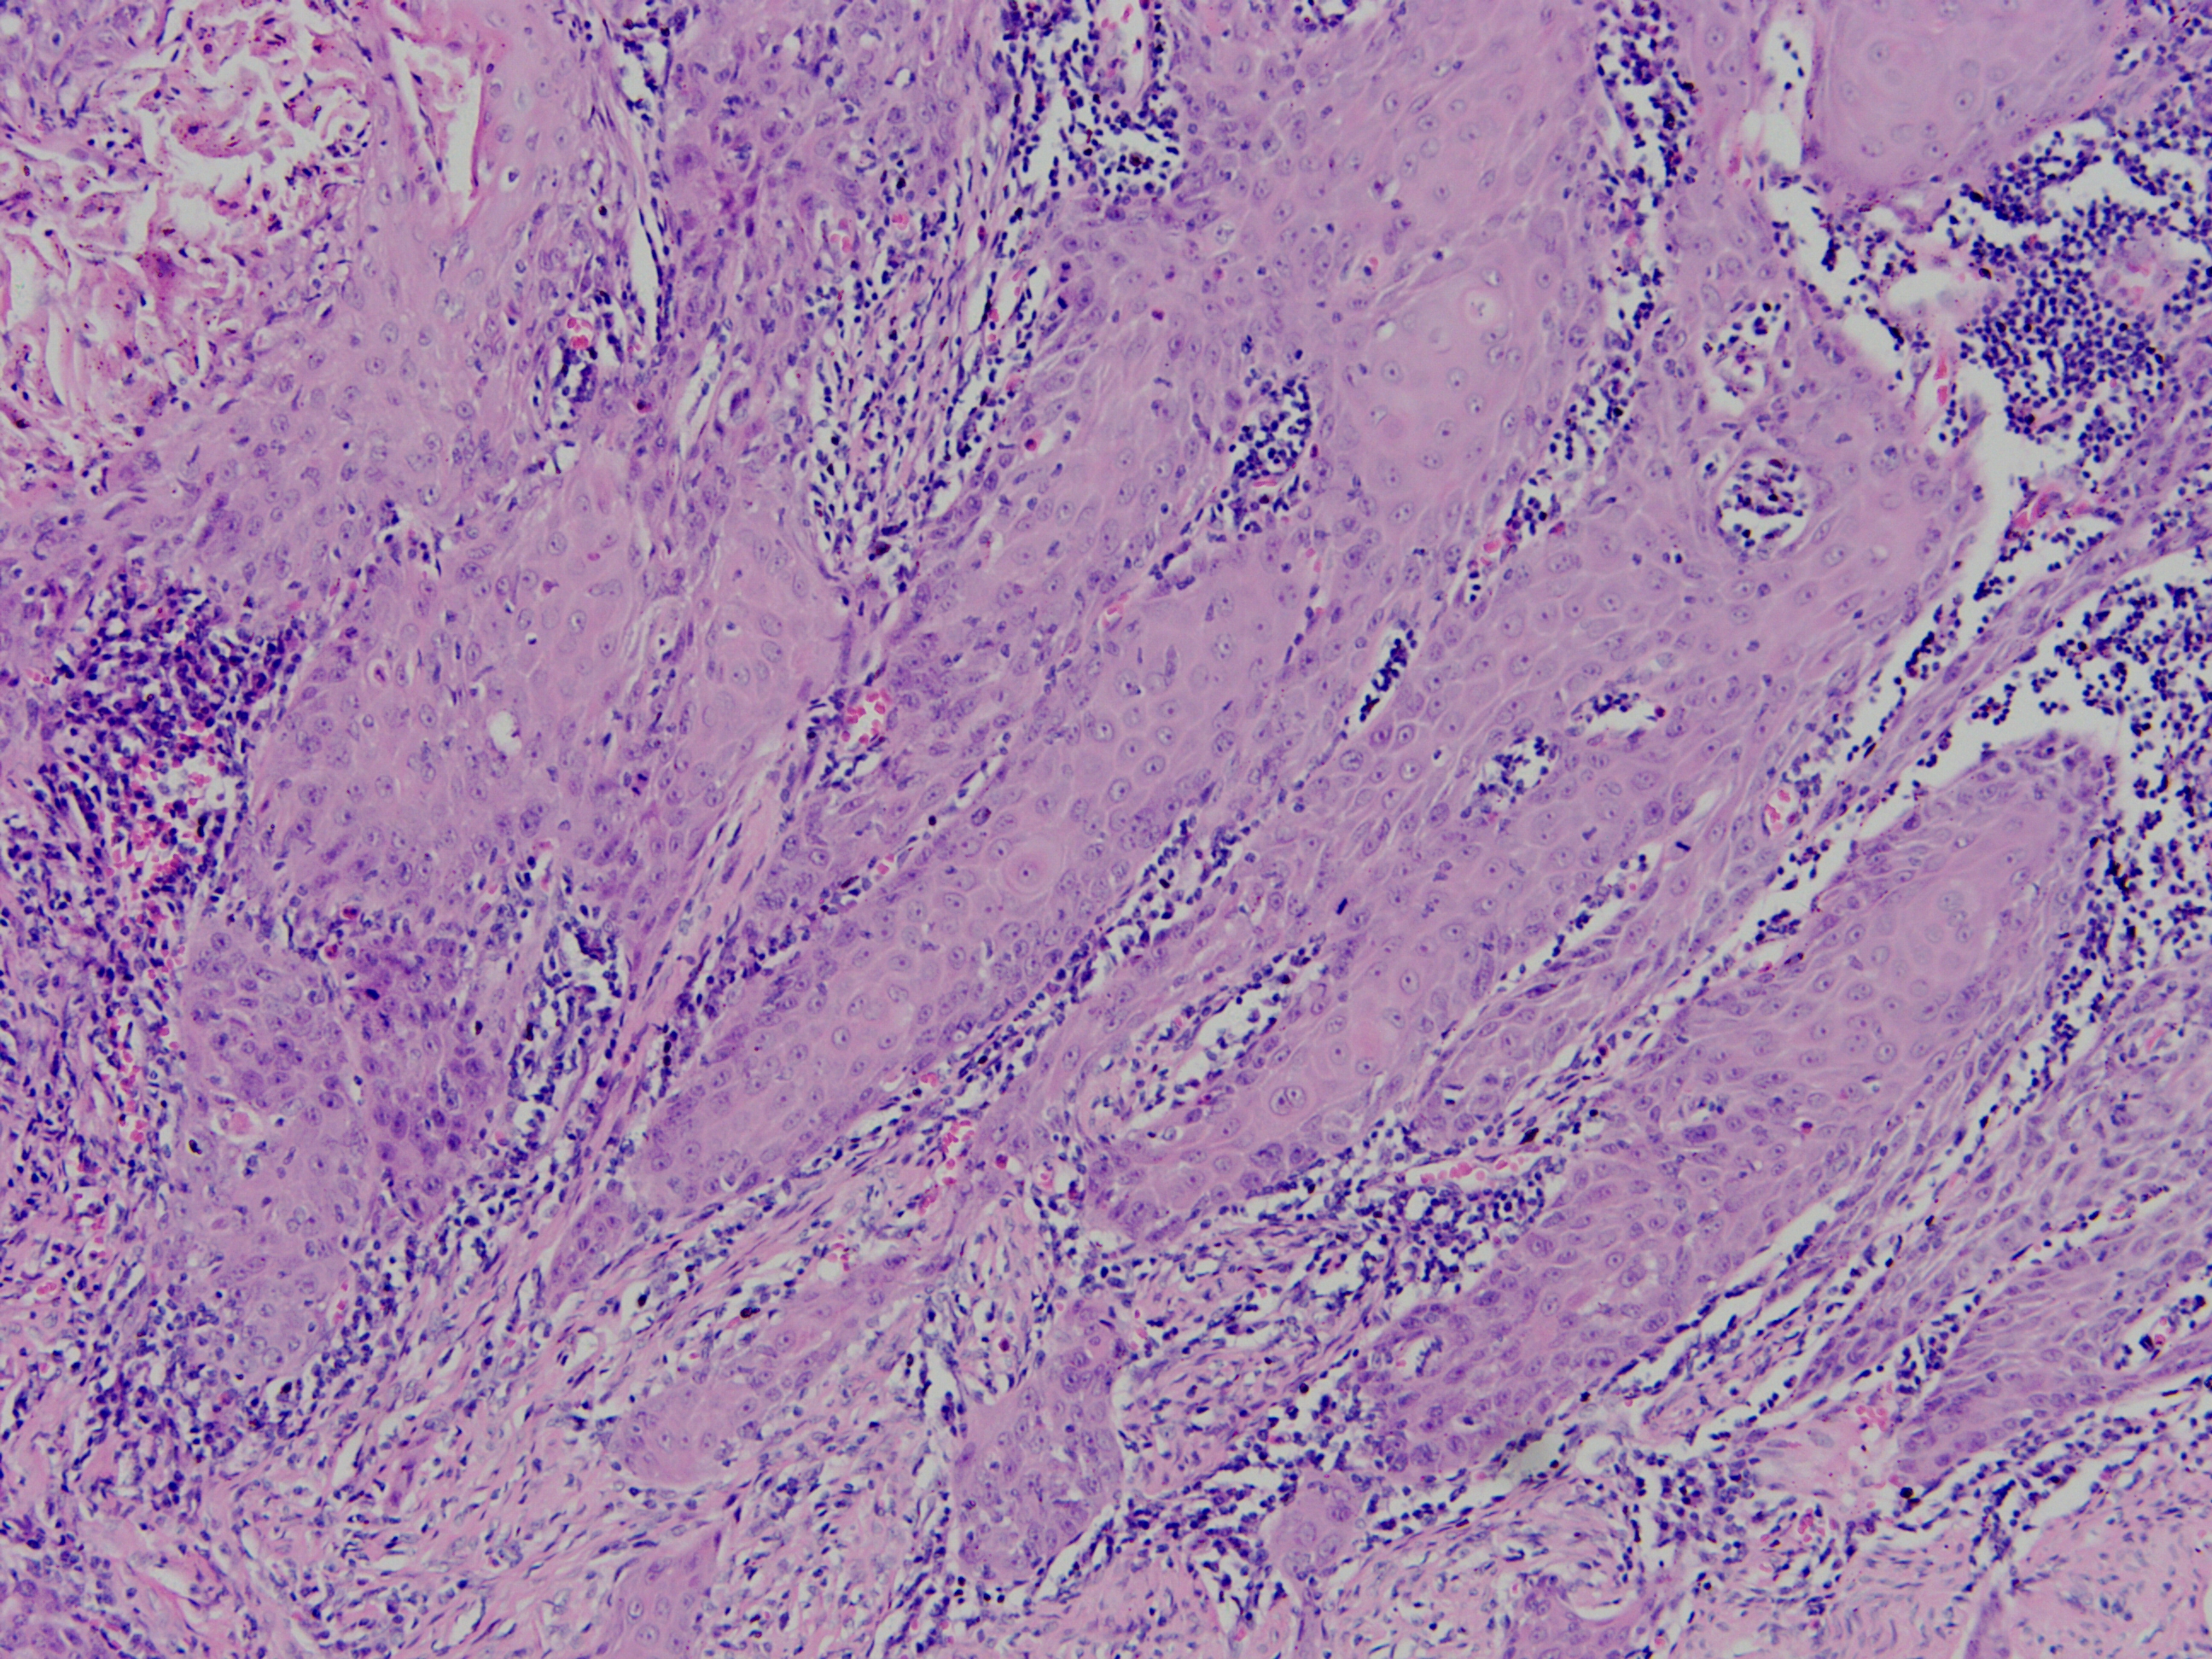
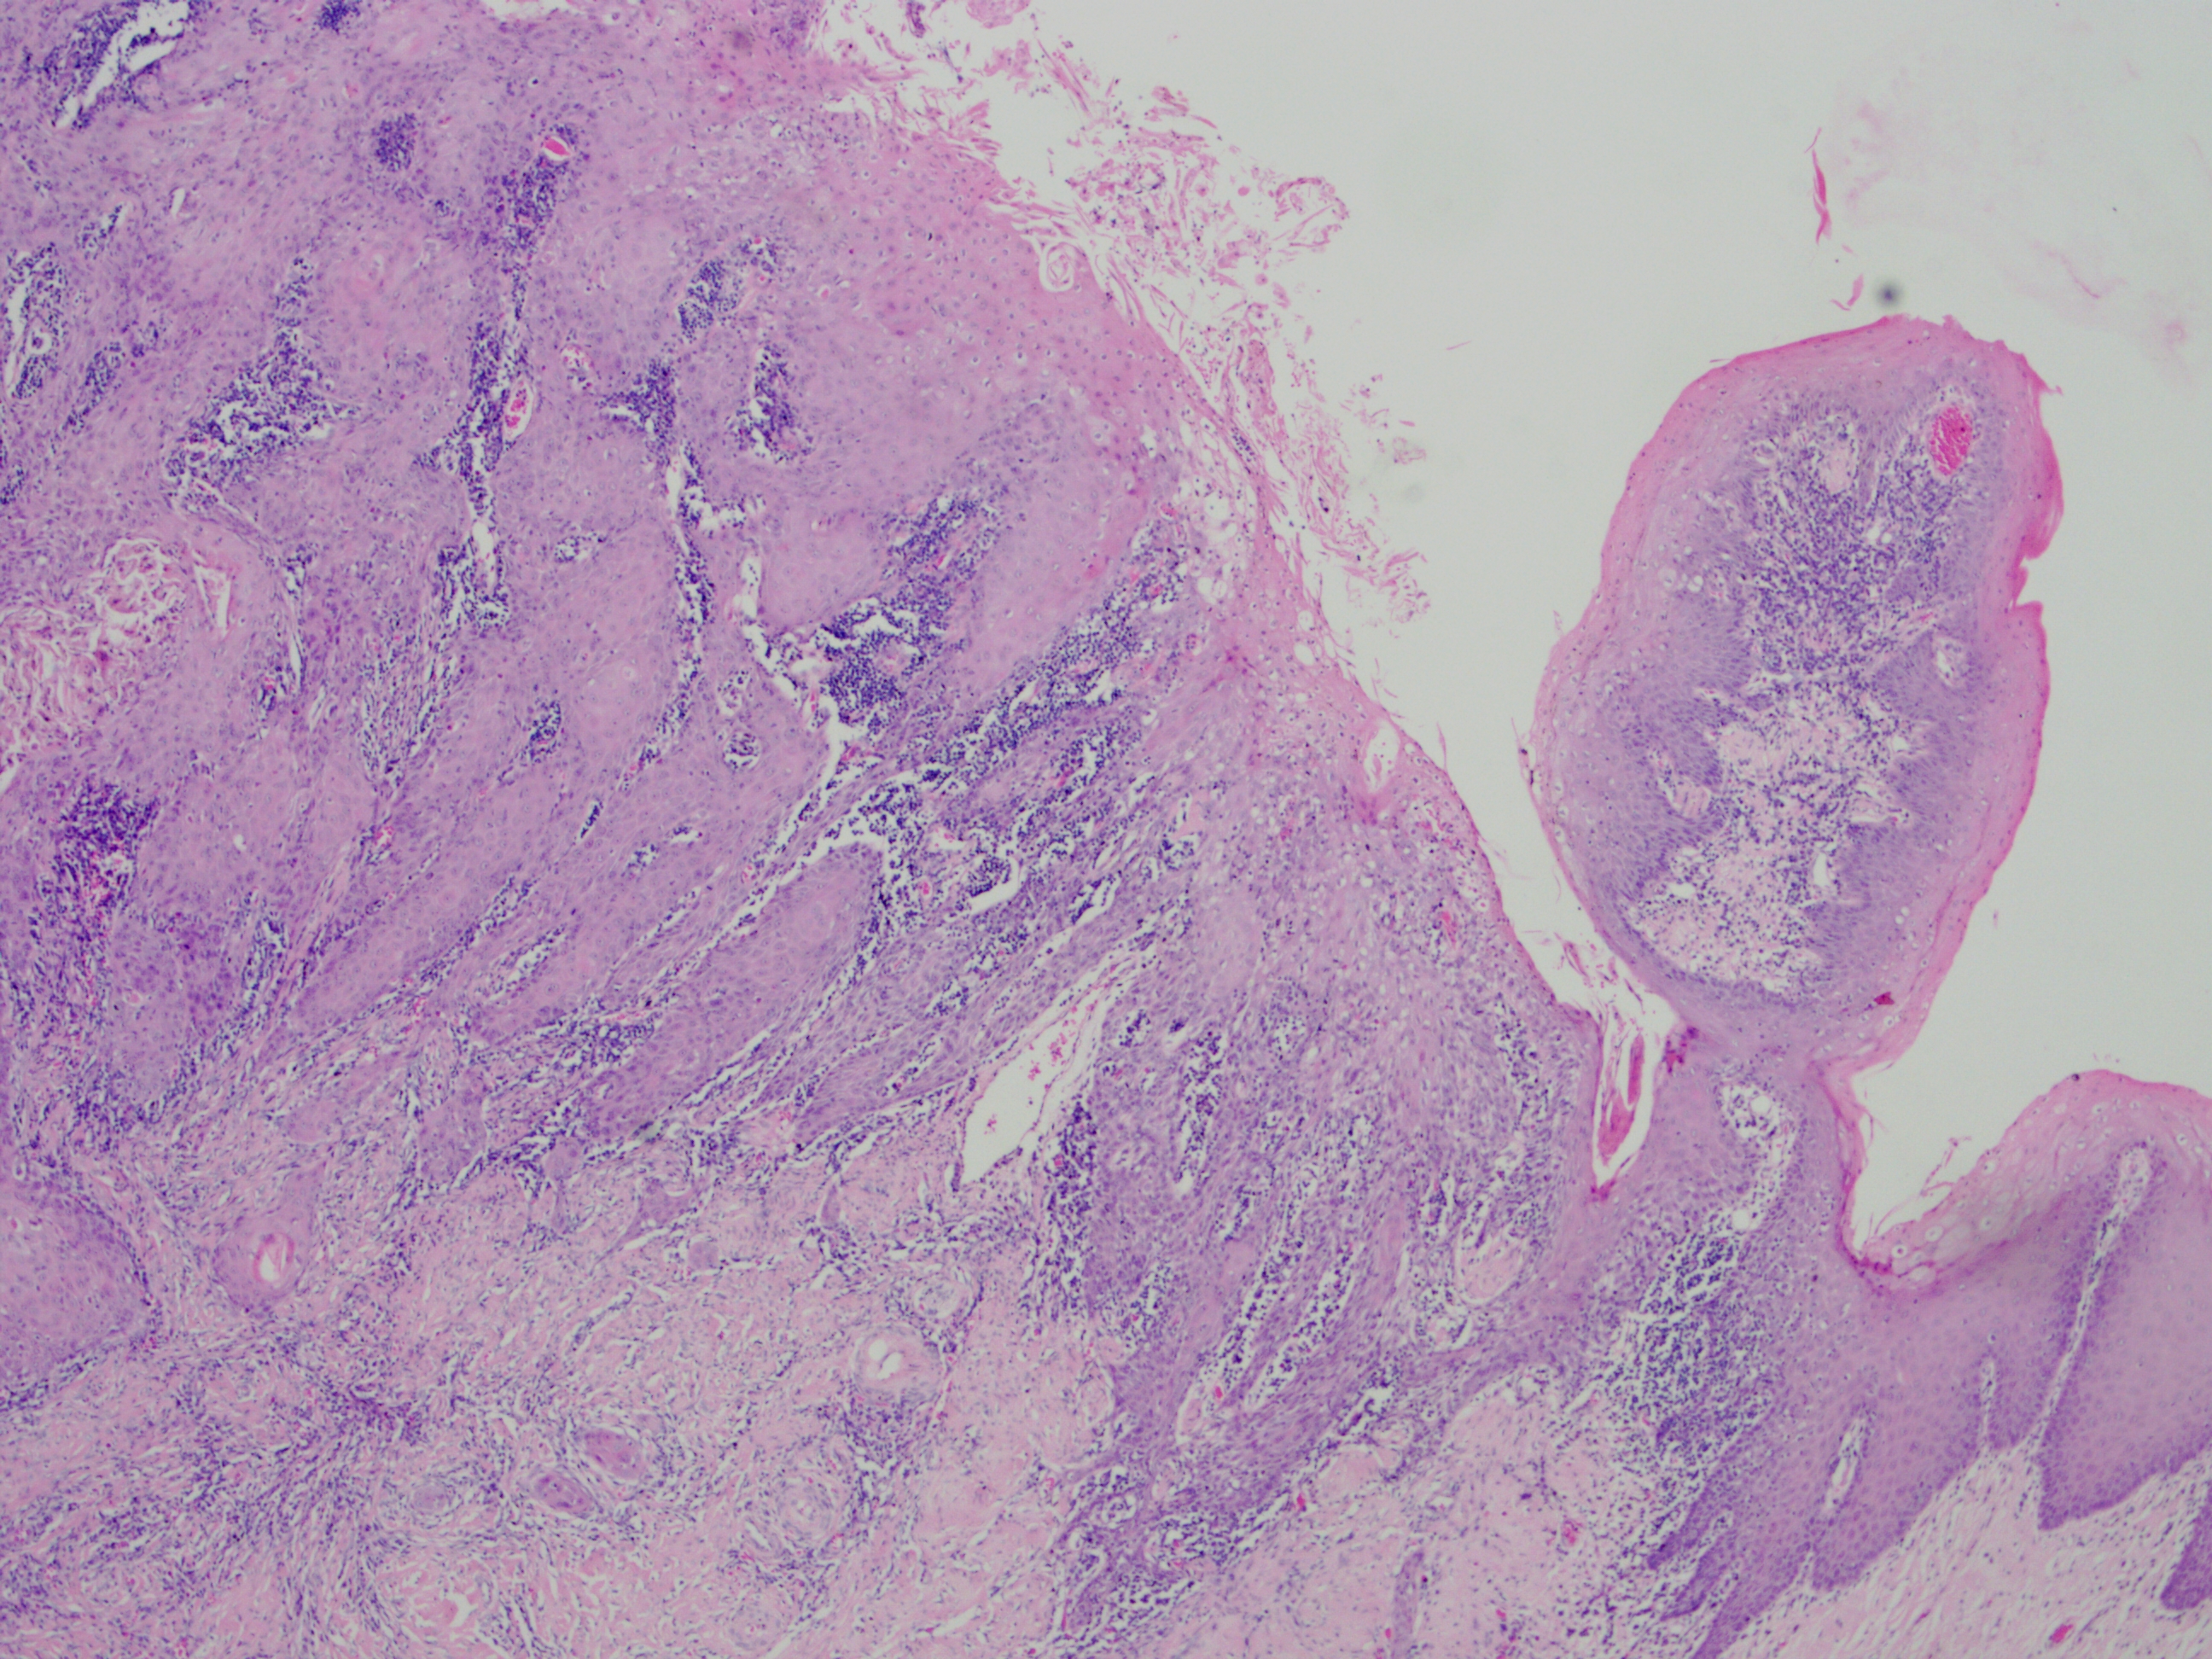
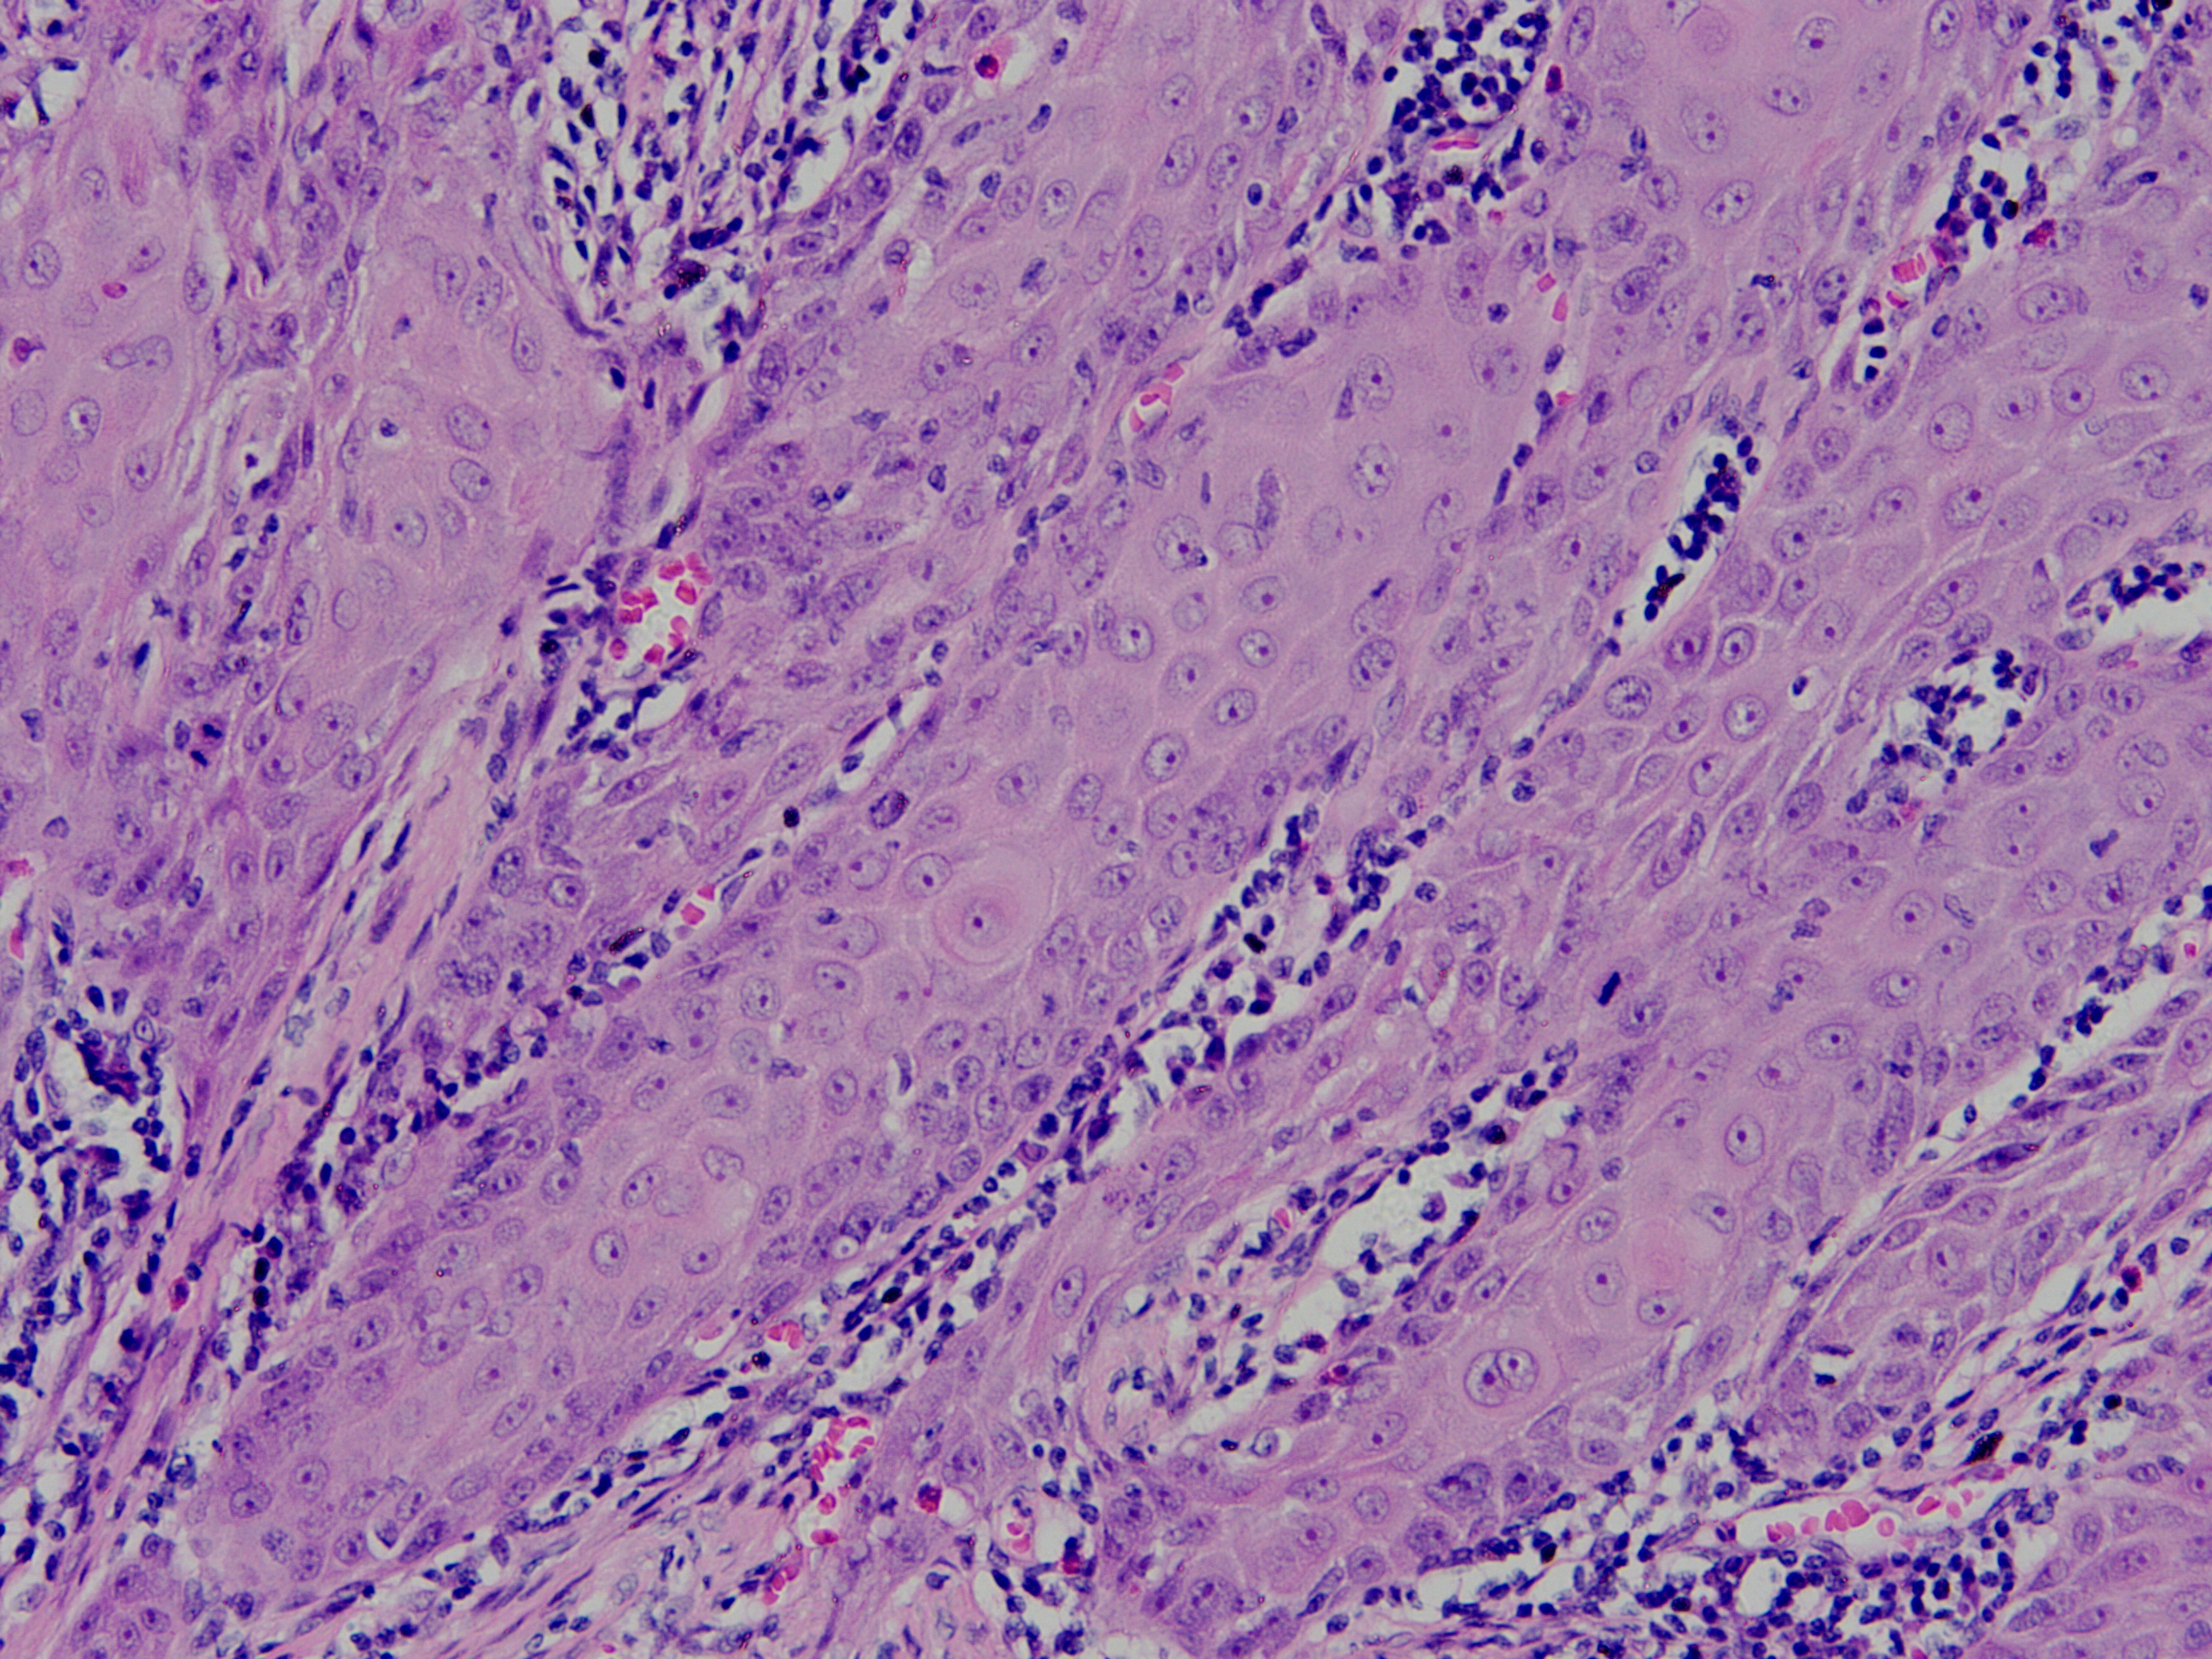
Light microscopy, hematoxylin and eosin stain, tissue from the gingiva or jaw. In view is the tumor at total magnifications of 100×, 40× and 200×, in that order.
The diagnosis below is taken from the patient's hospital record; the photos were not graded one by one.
Diagnosis: squamous cell carcinoma
Tumor differentiation: well differentiated